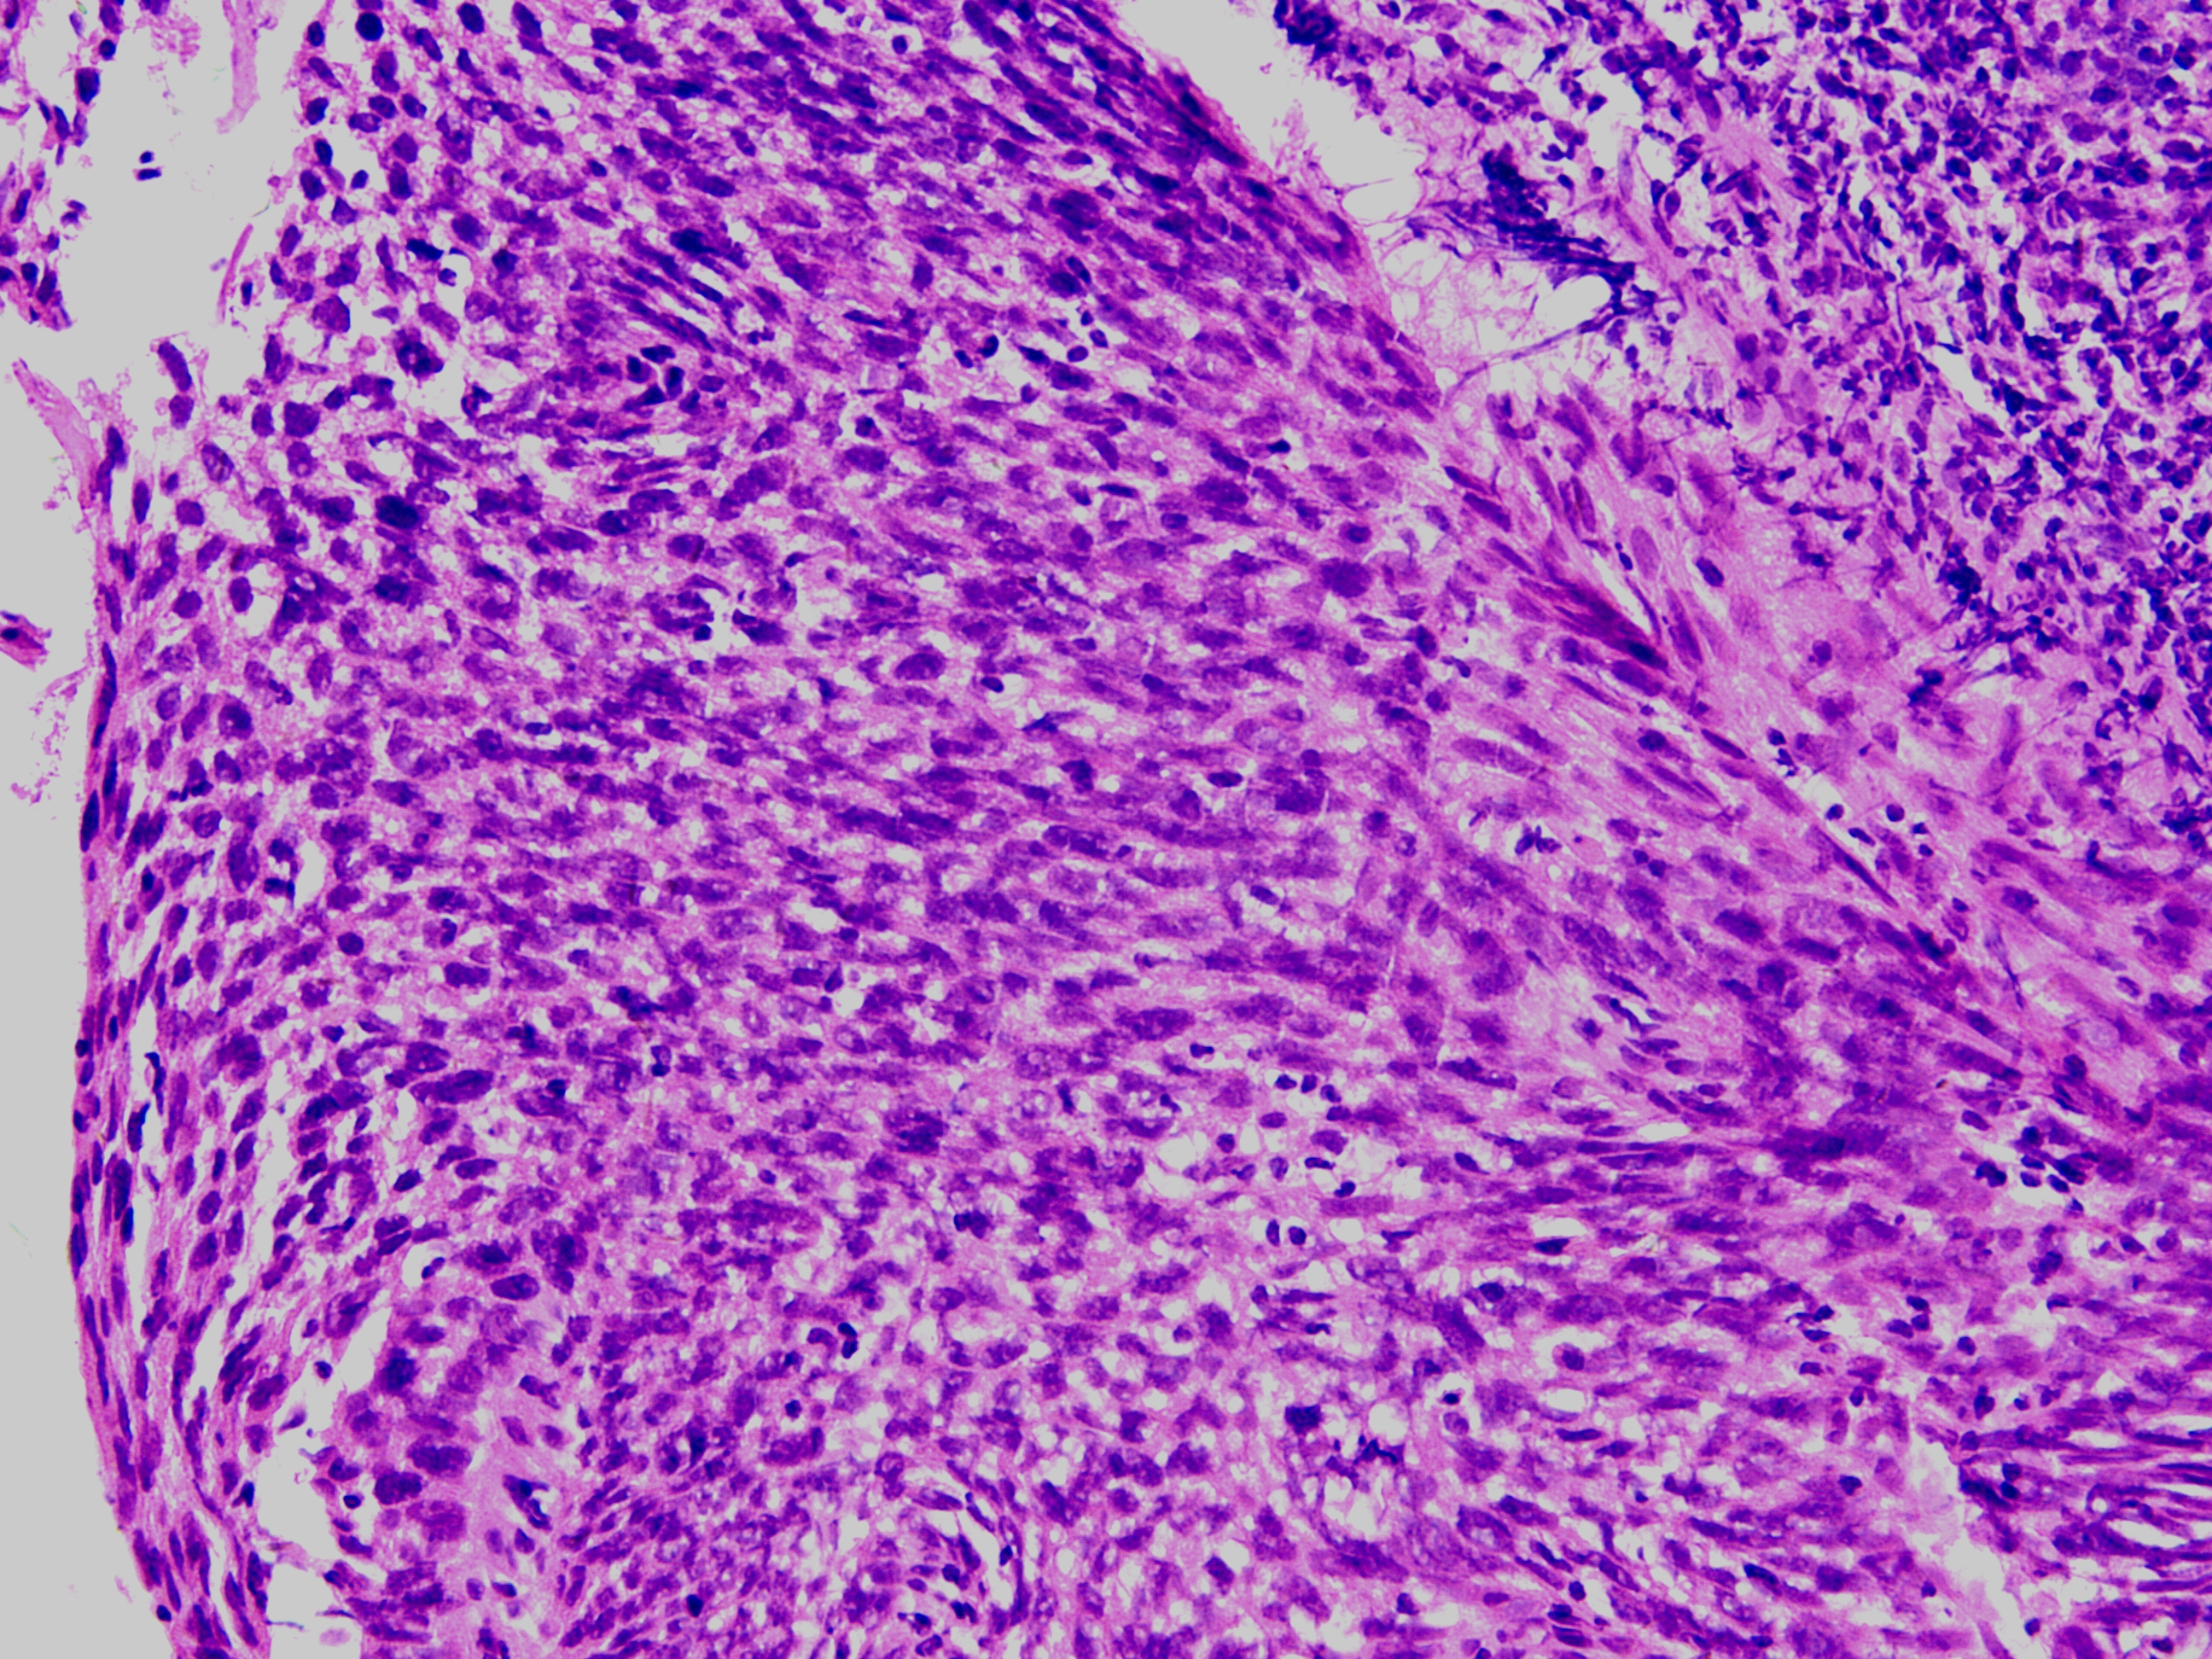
Above: ×200.
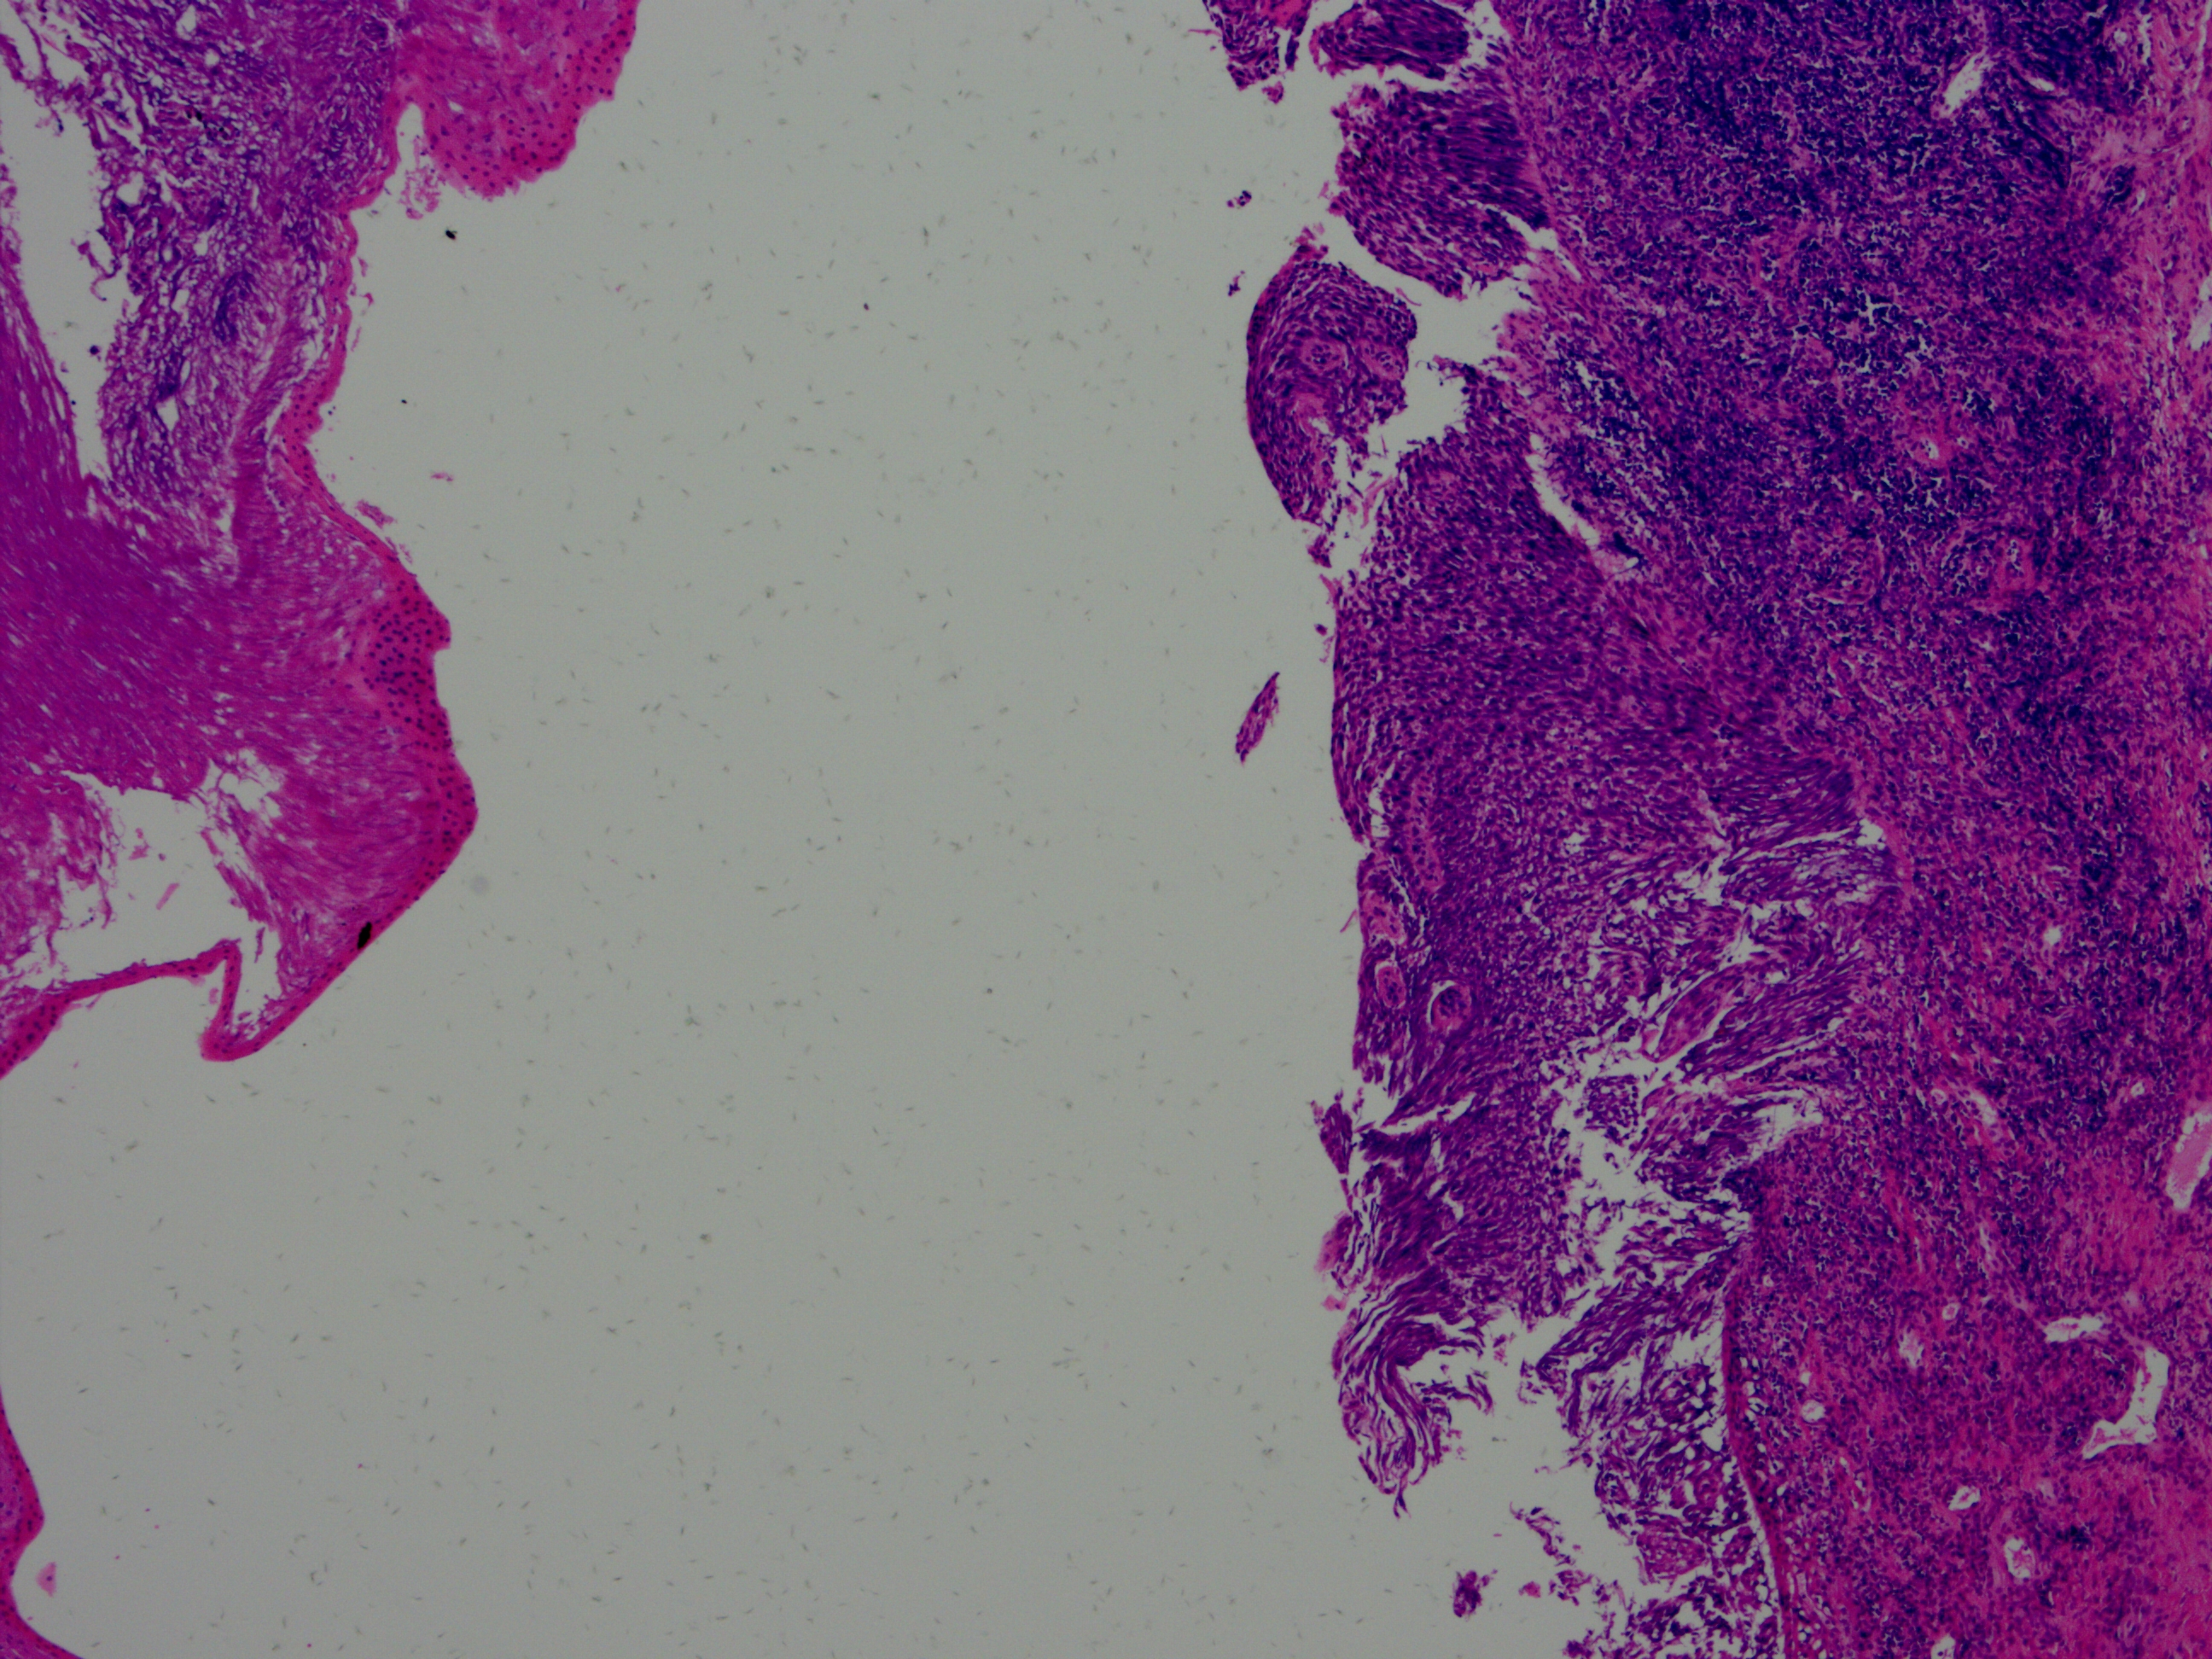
Above: ×40.
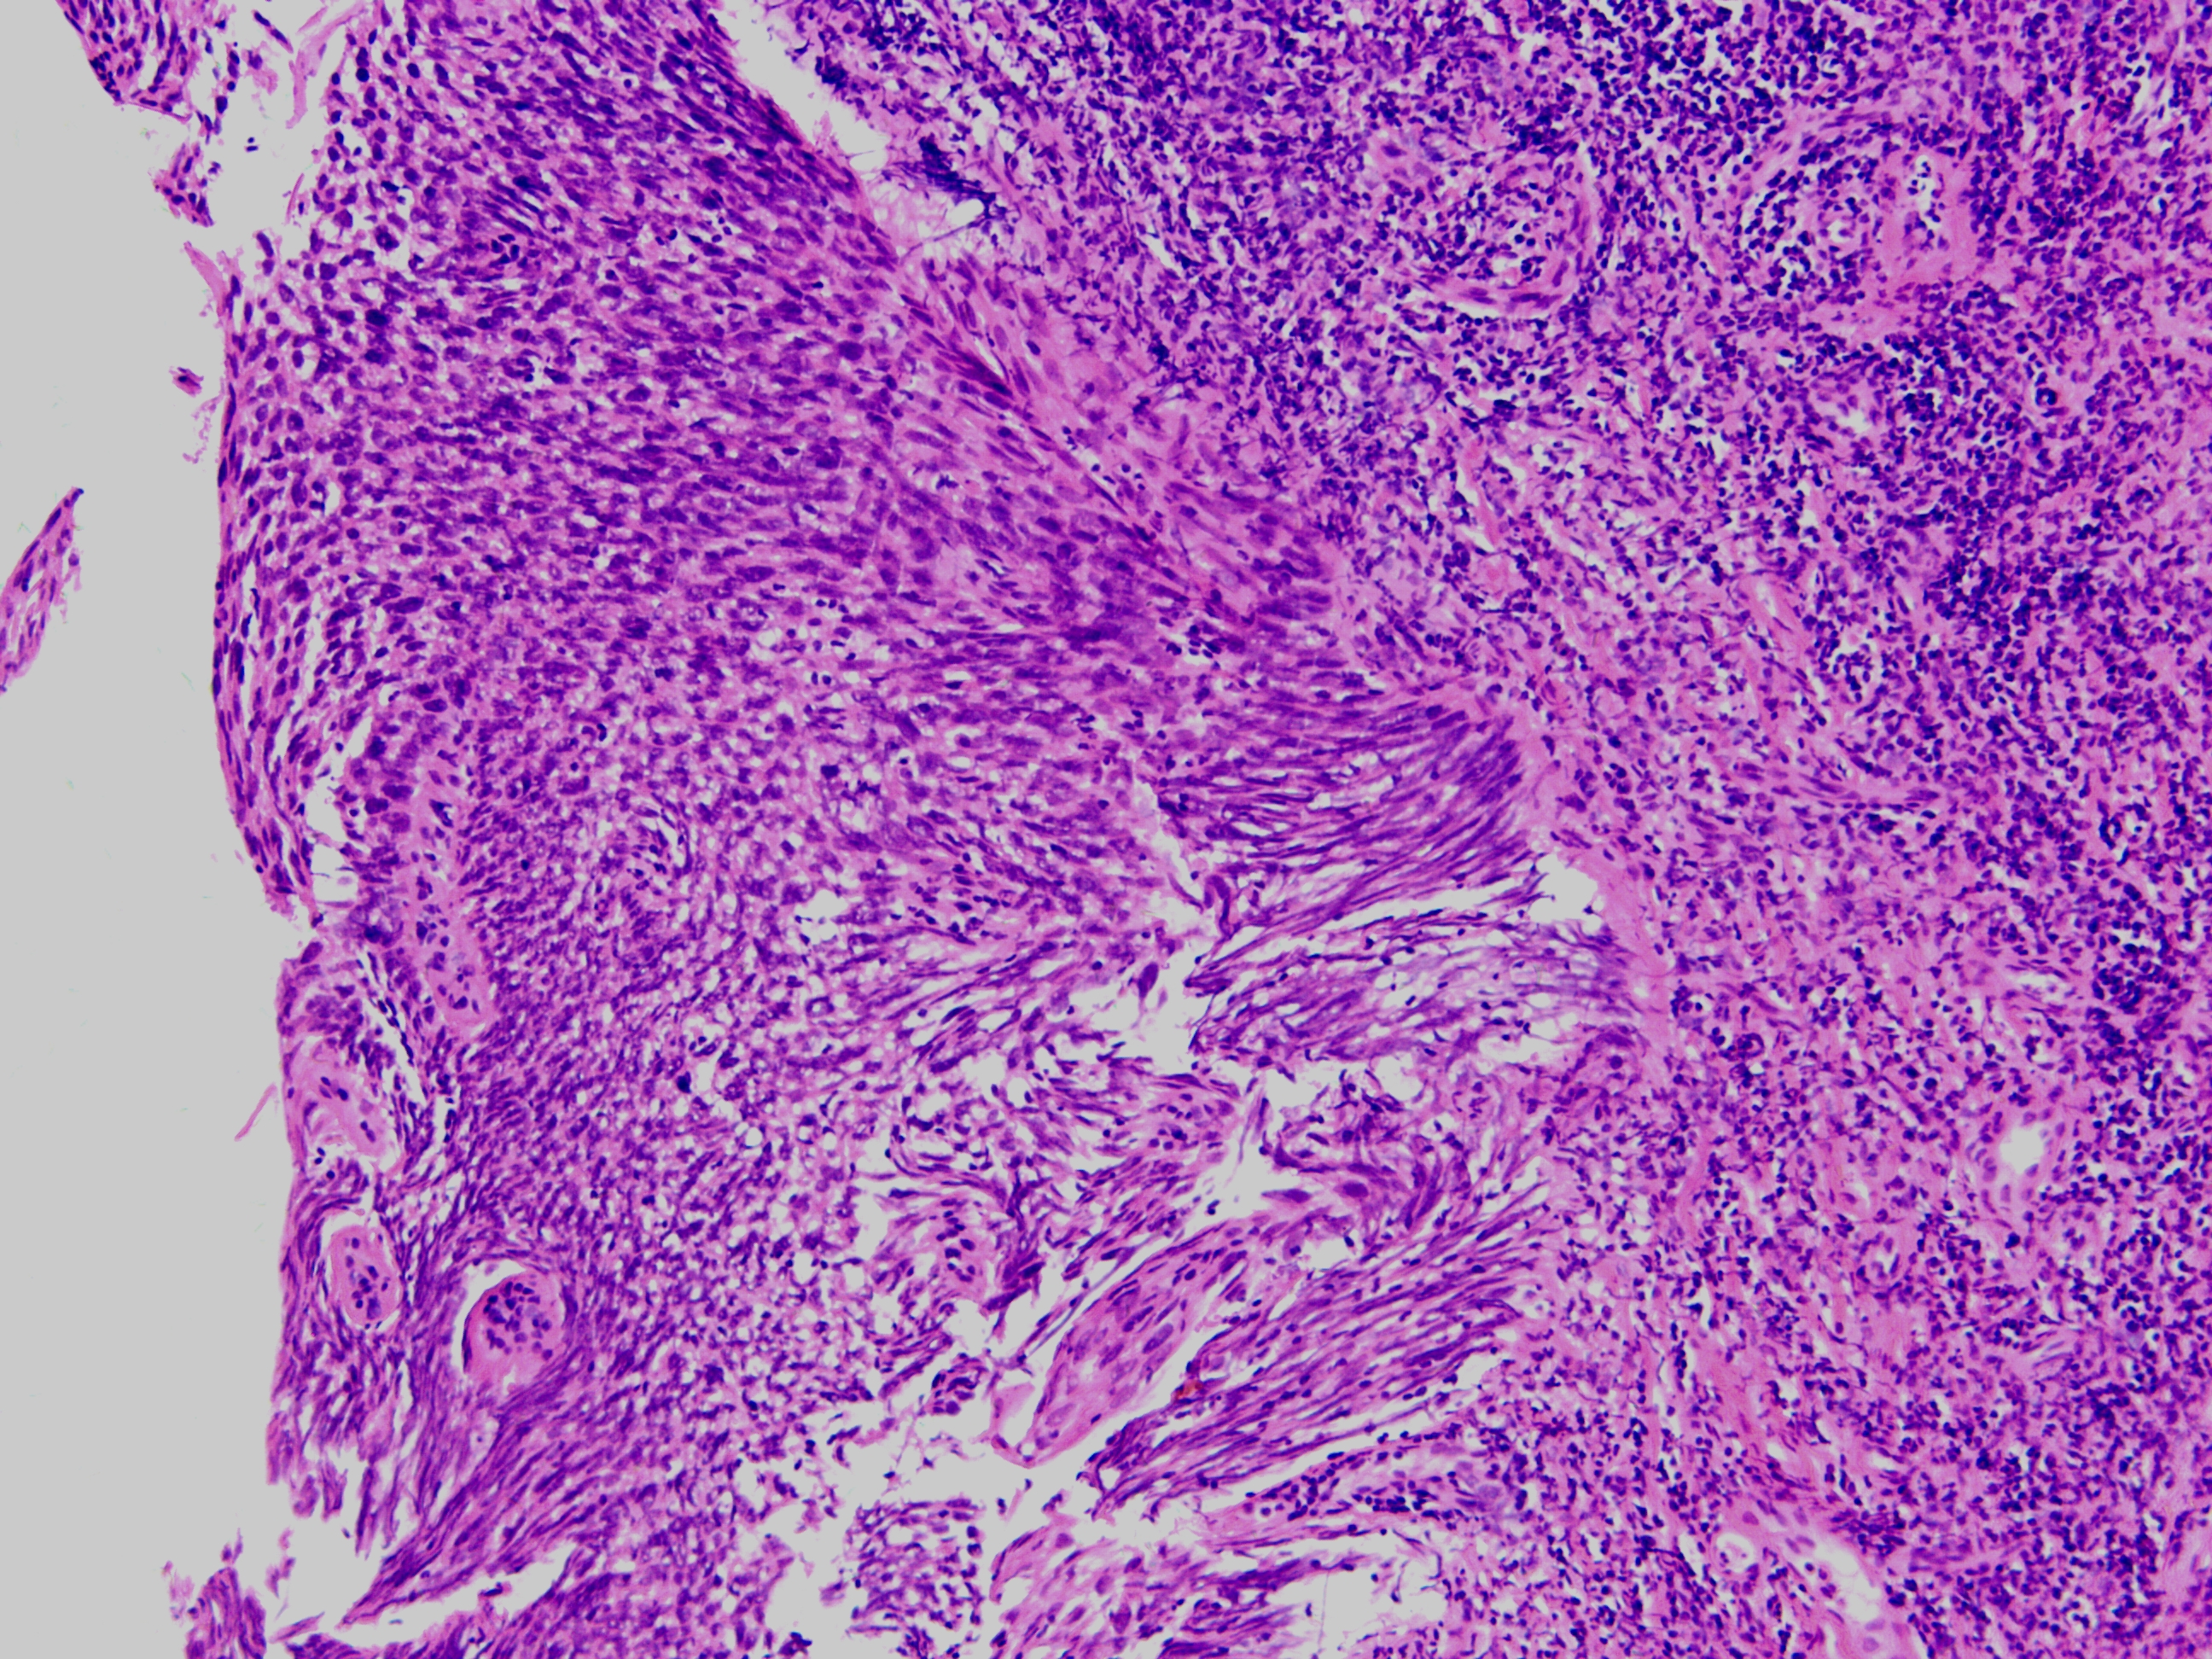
Above: ×100.
Histology of a lesion of the tongue (H&E). The pathologist photographed the lesion.
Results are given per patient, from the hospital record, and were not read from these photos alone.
Pathology gave a diagnosis of well differentiated oral squamous cell carcinoma. There is no record of perineural invasion or intravascular tumor emboli. The resection margin was negative.